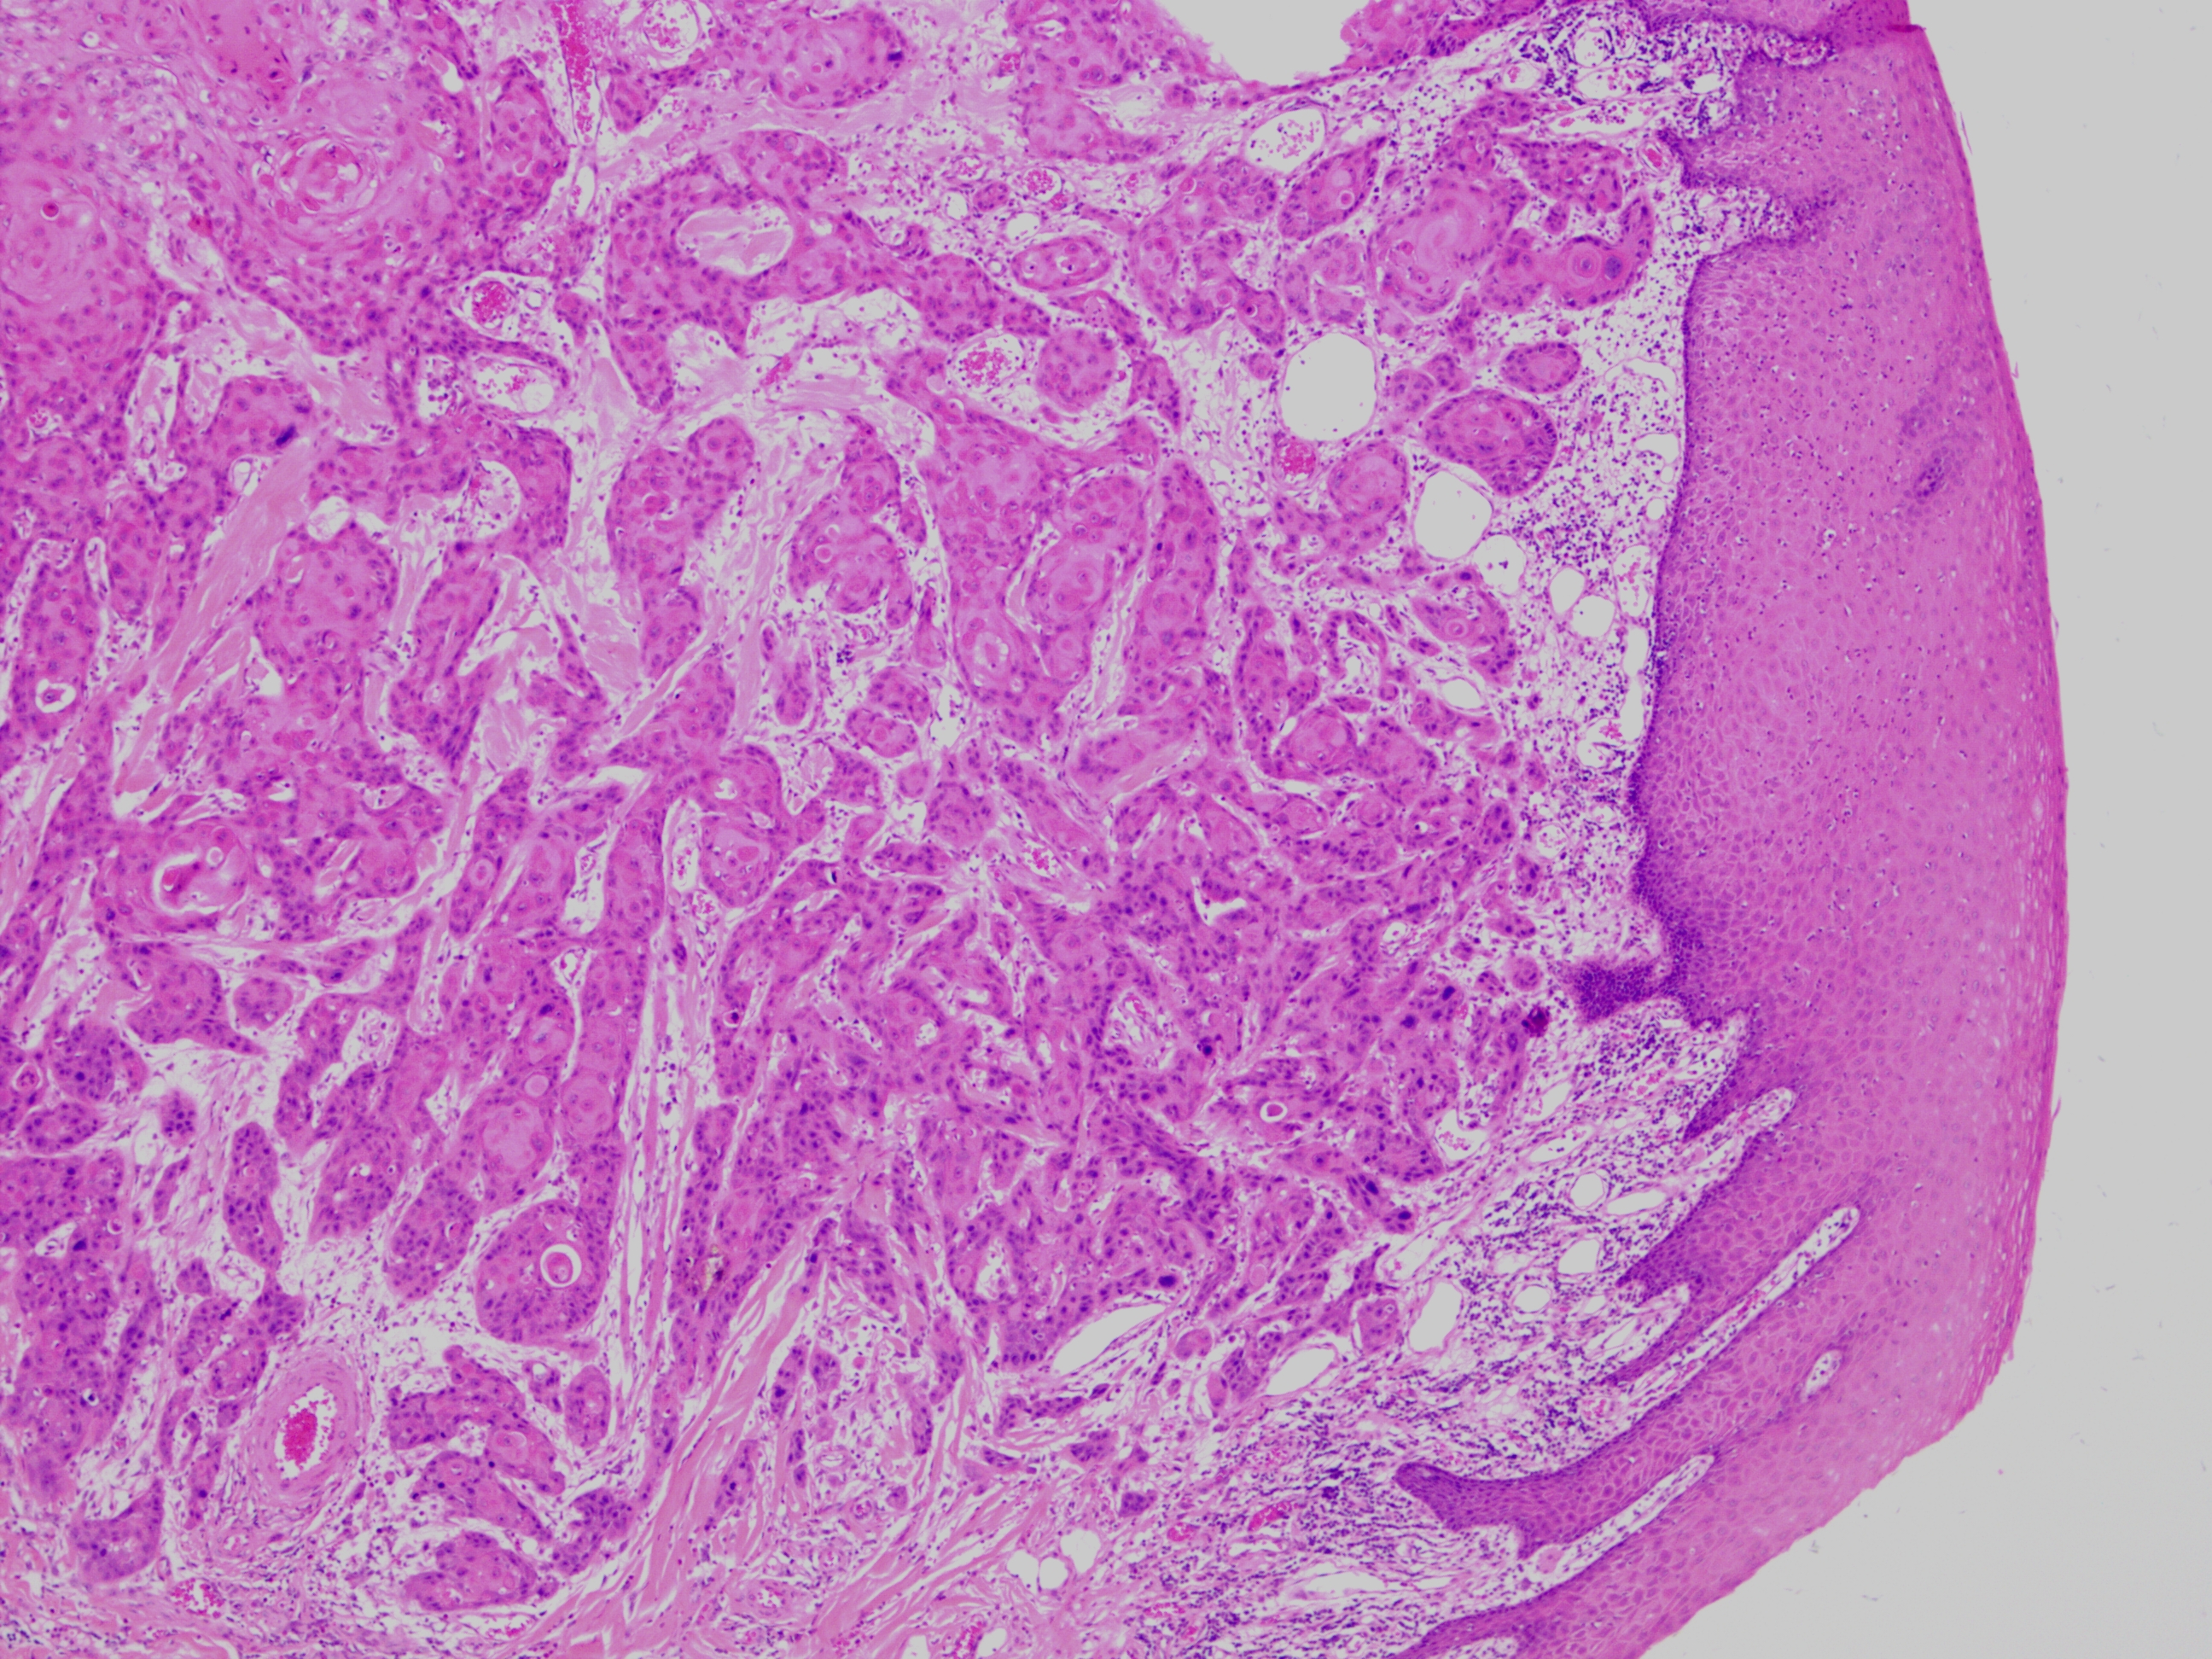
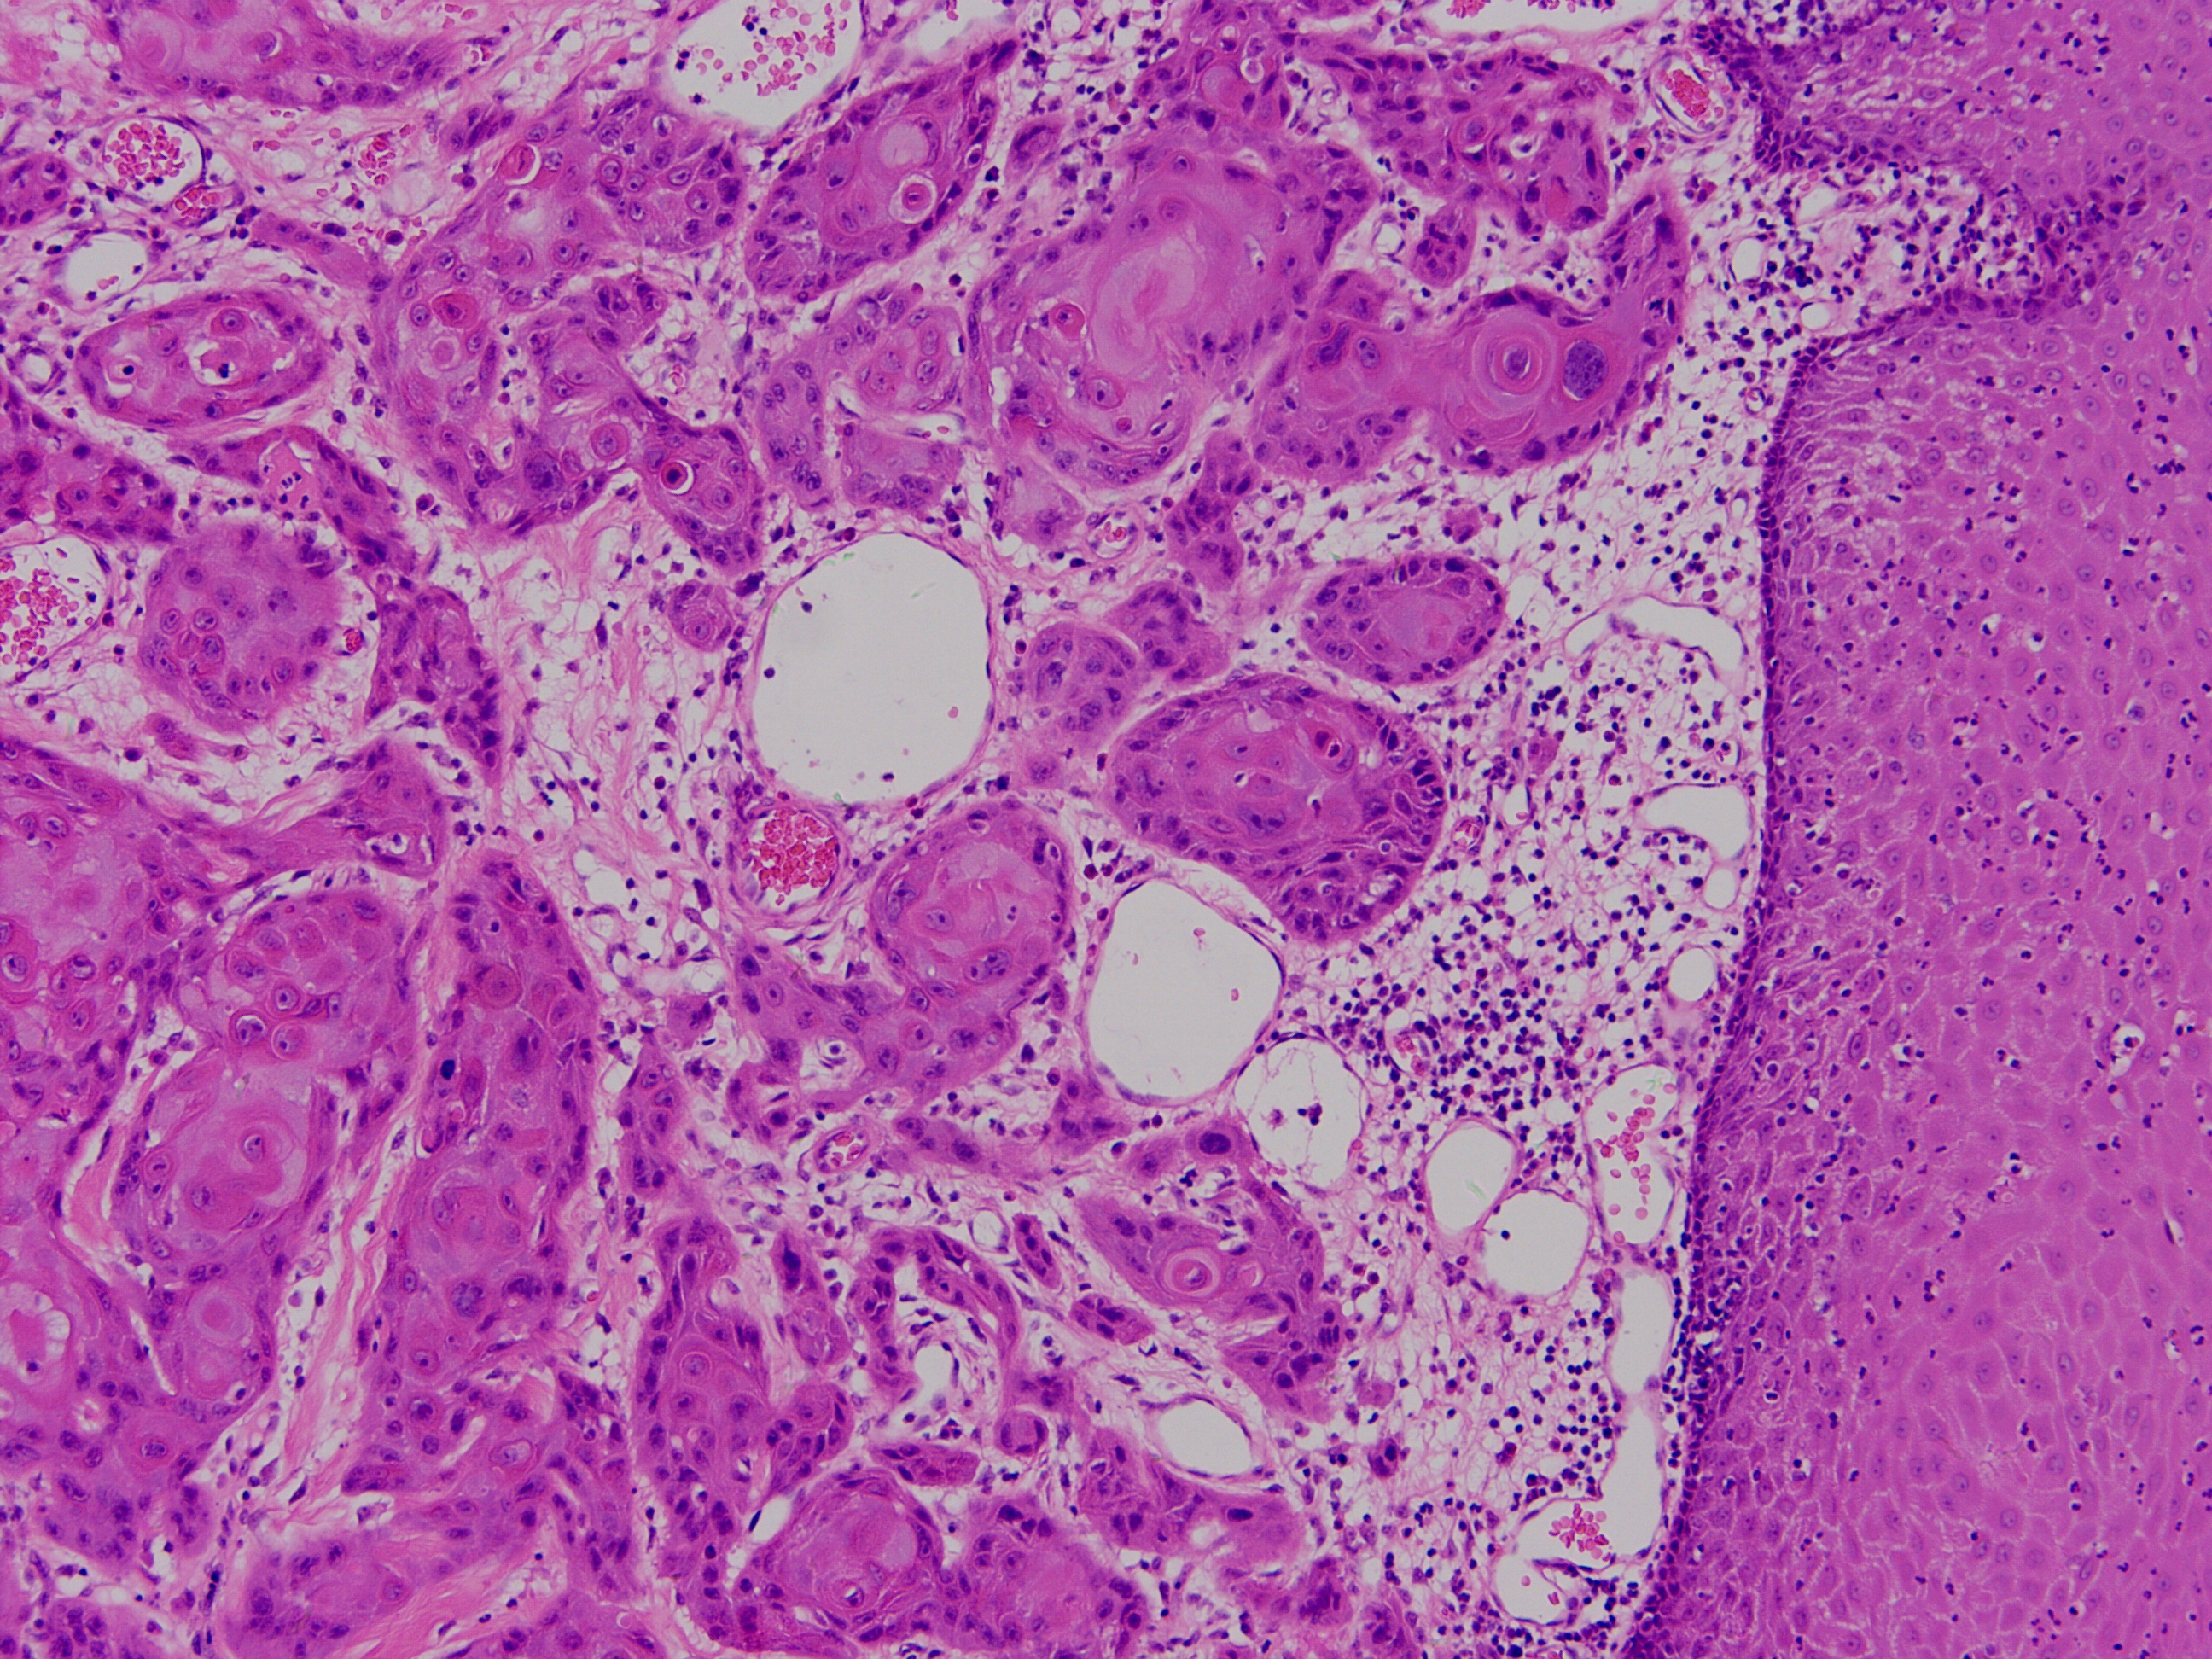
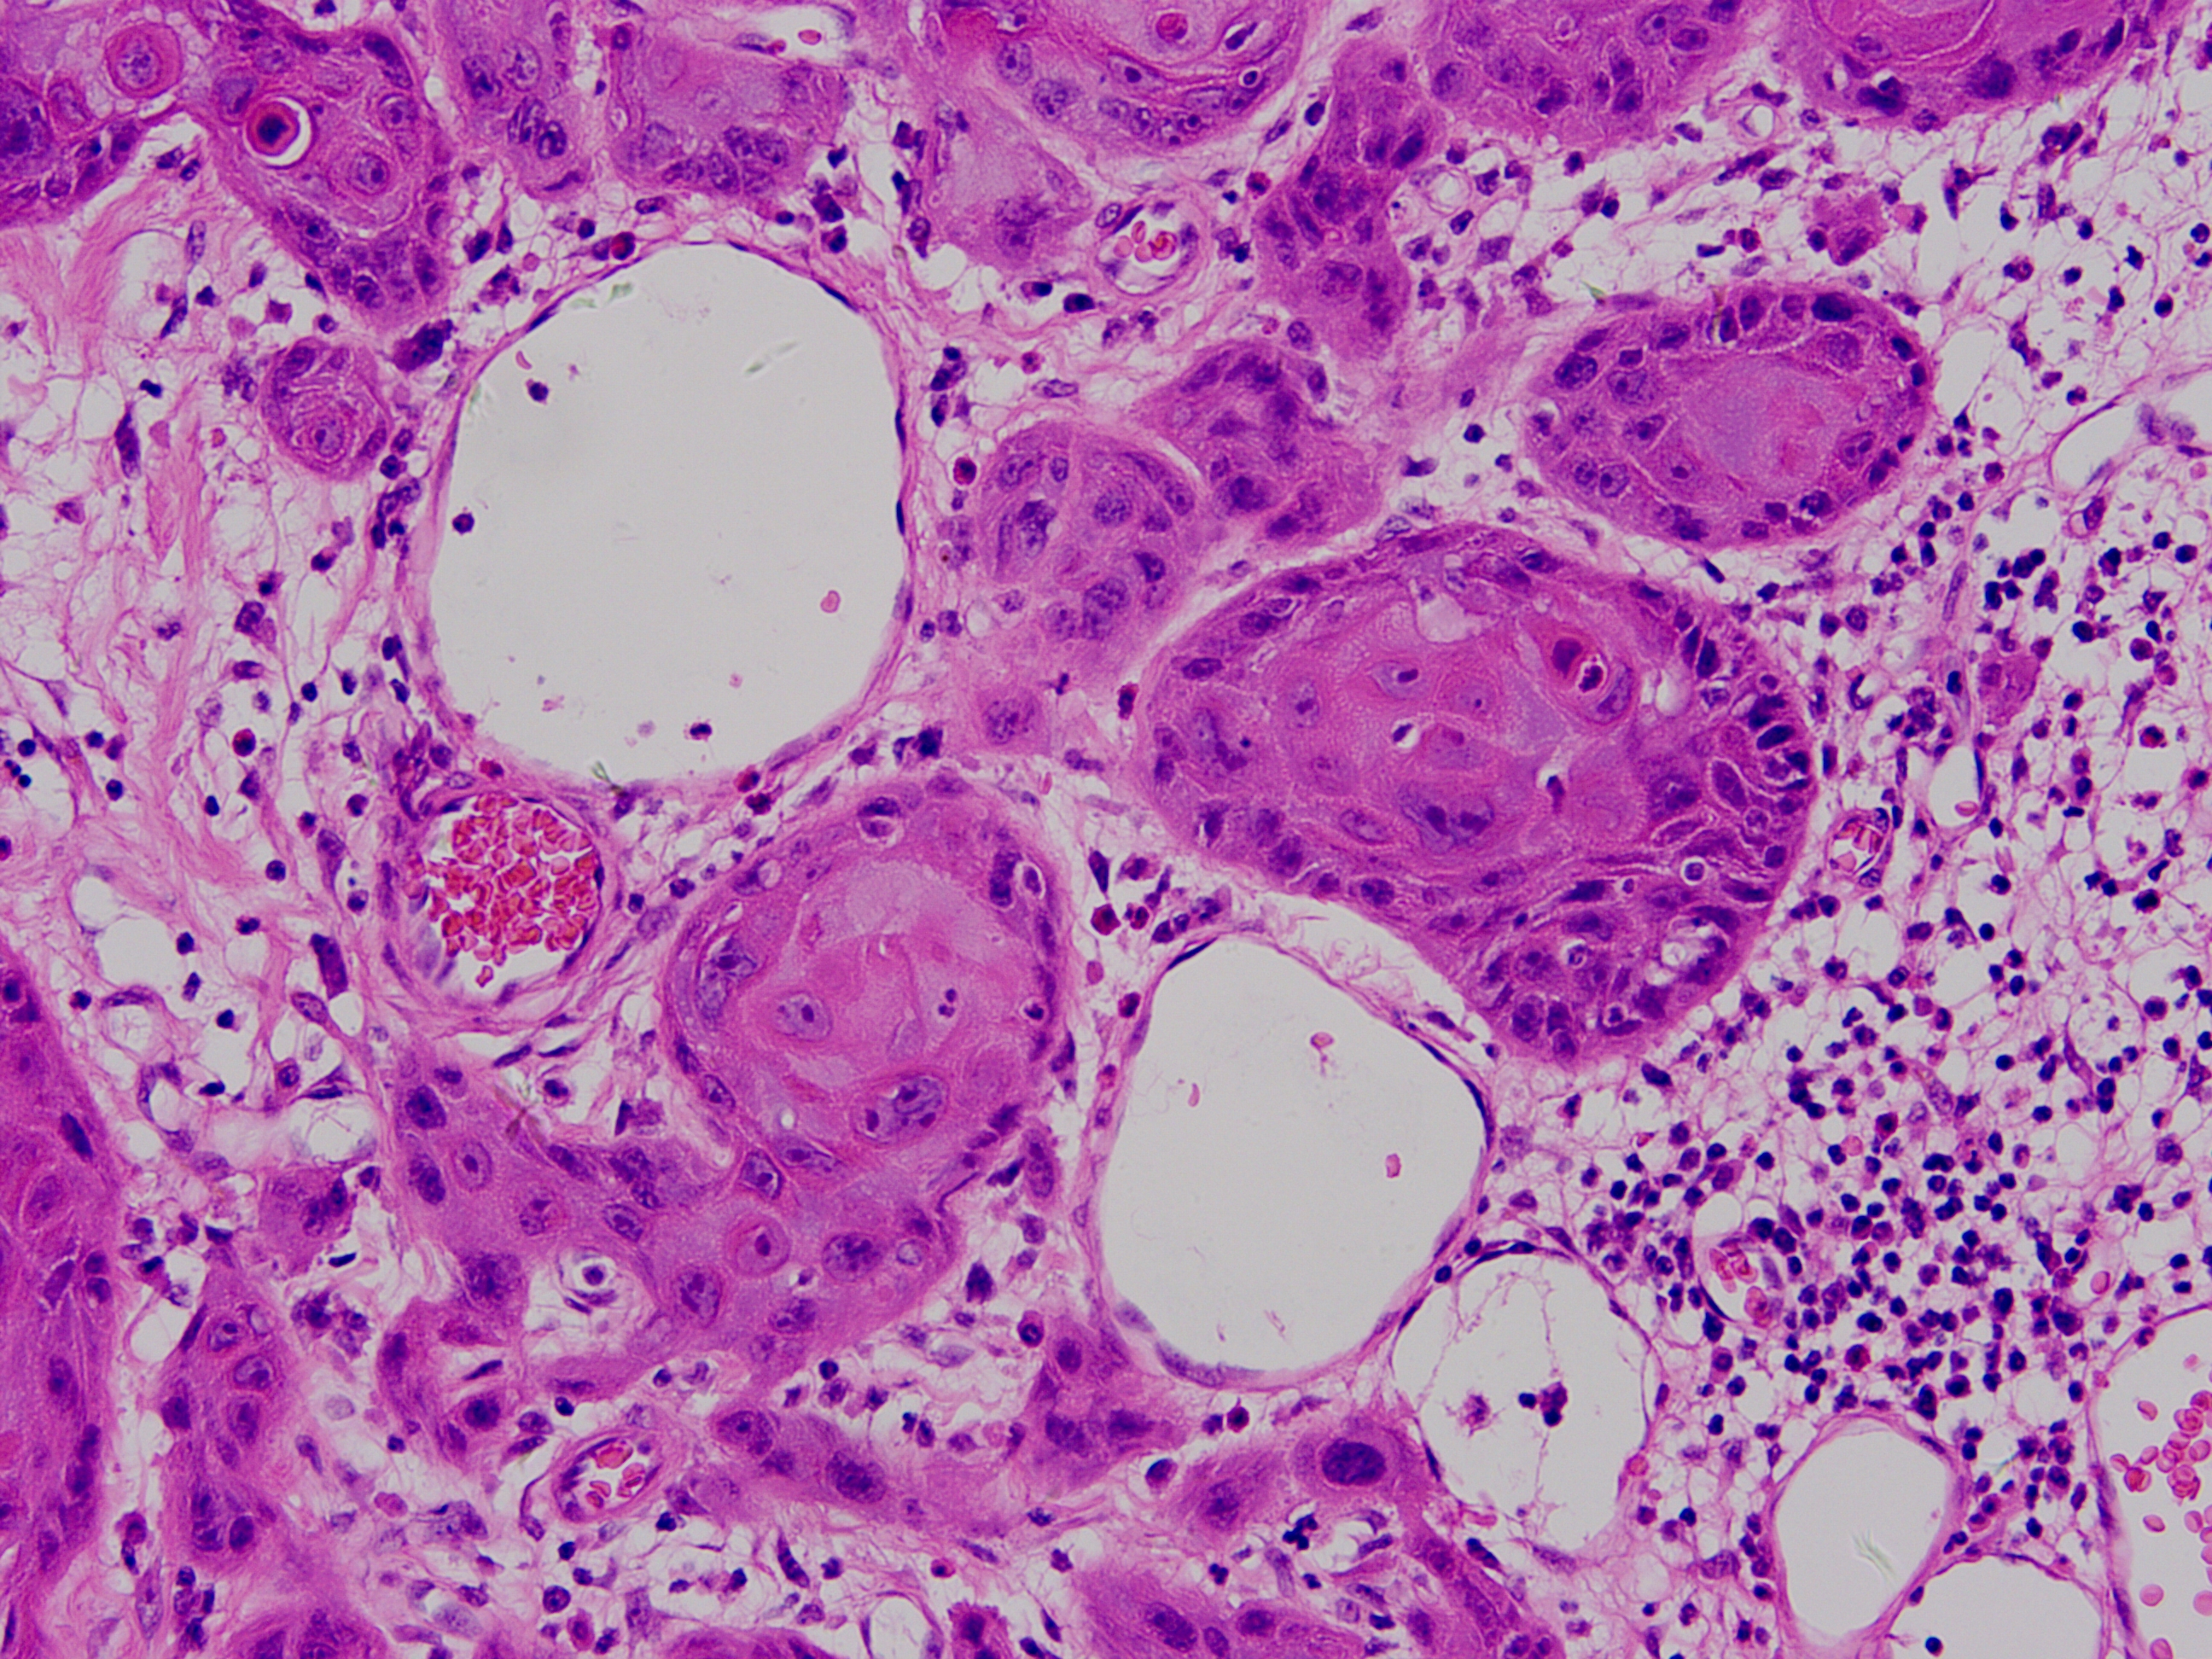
Hematoxylin and eosin section from the inner cheek, with the lesion photographed through the microscope at ×40, ×100 and ×200, in that order.
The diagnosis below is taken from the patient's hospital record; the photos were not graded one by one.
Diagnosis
Squamous cell carcinoma, moderately differentiated.